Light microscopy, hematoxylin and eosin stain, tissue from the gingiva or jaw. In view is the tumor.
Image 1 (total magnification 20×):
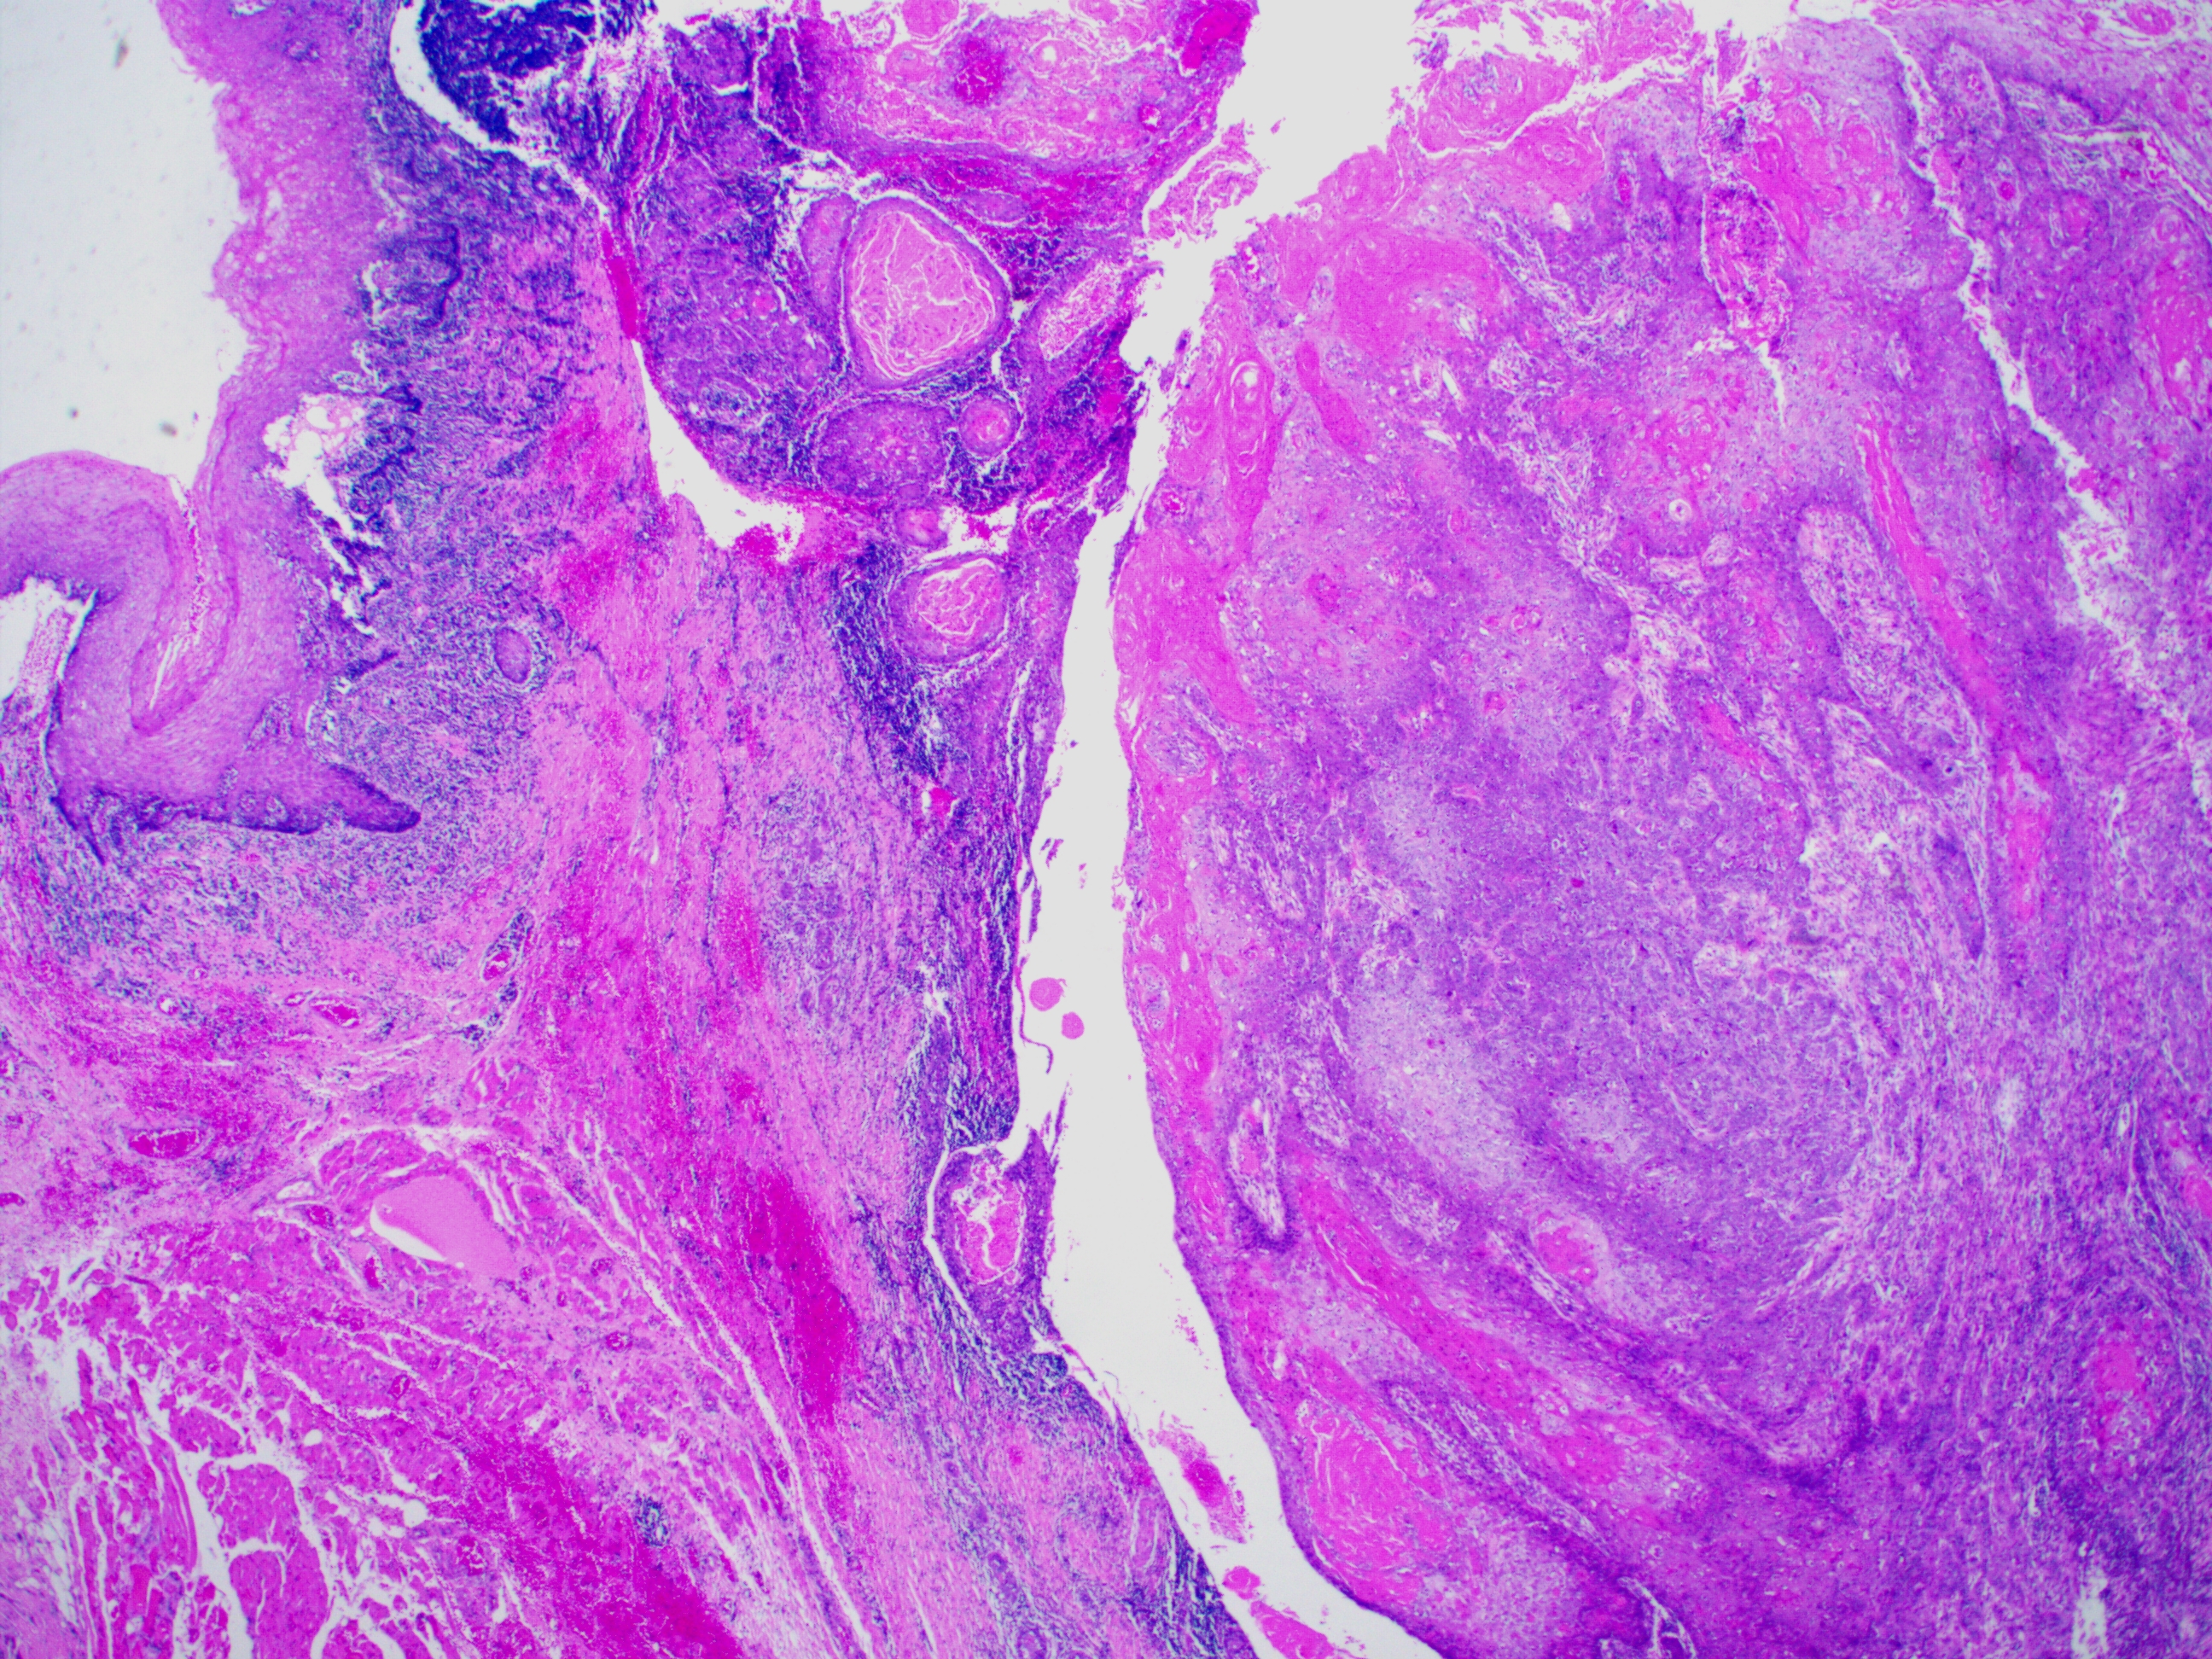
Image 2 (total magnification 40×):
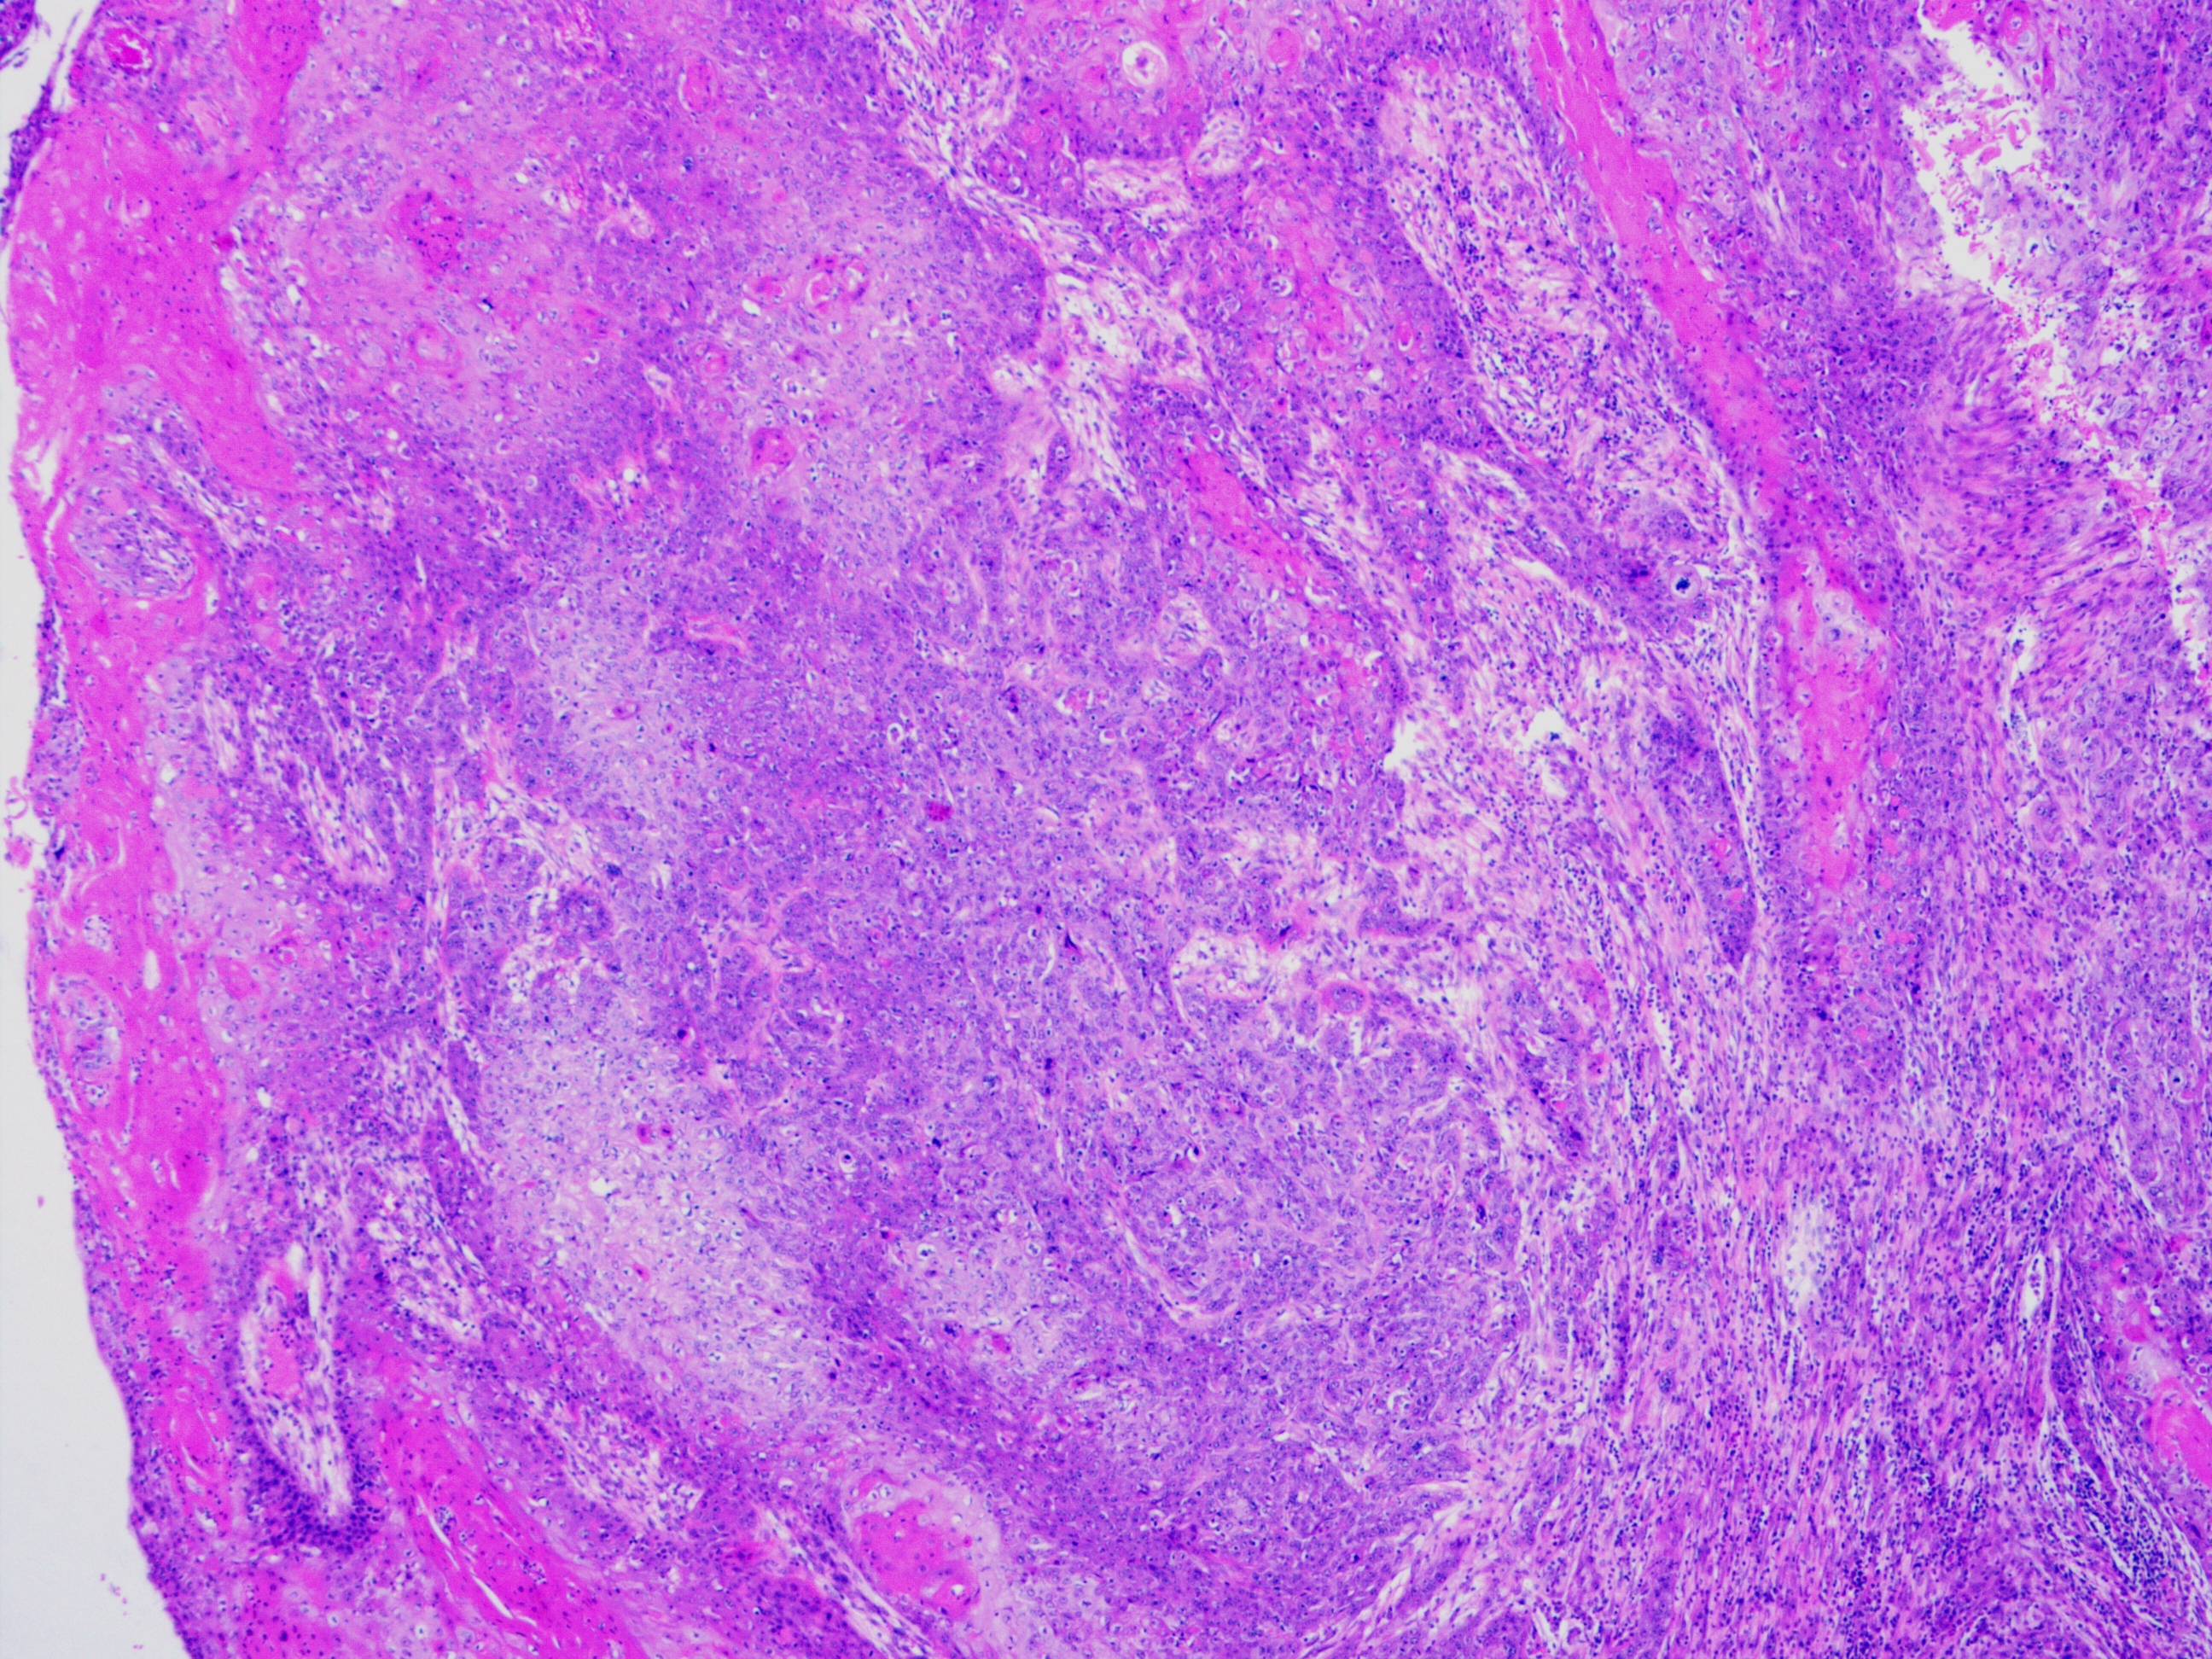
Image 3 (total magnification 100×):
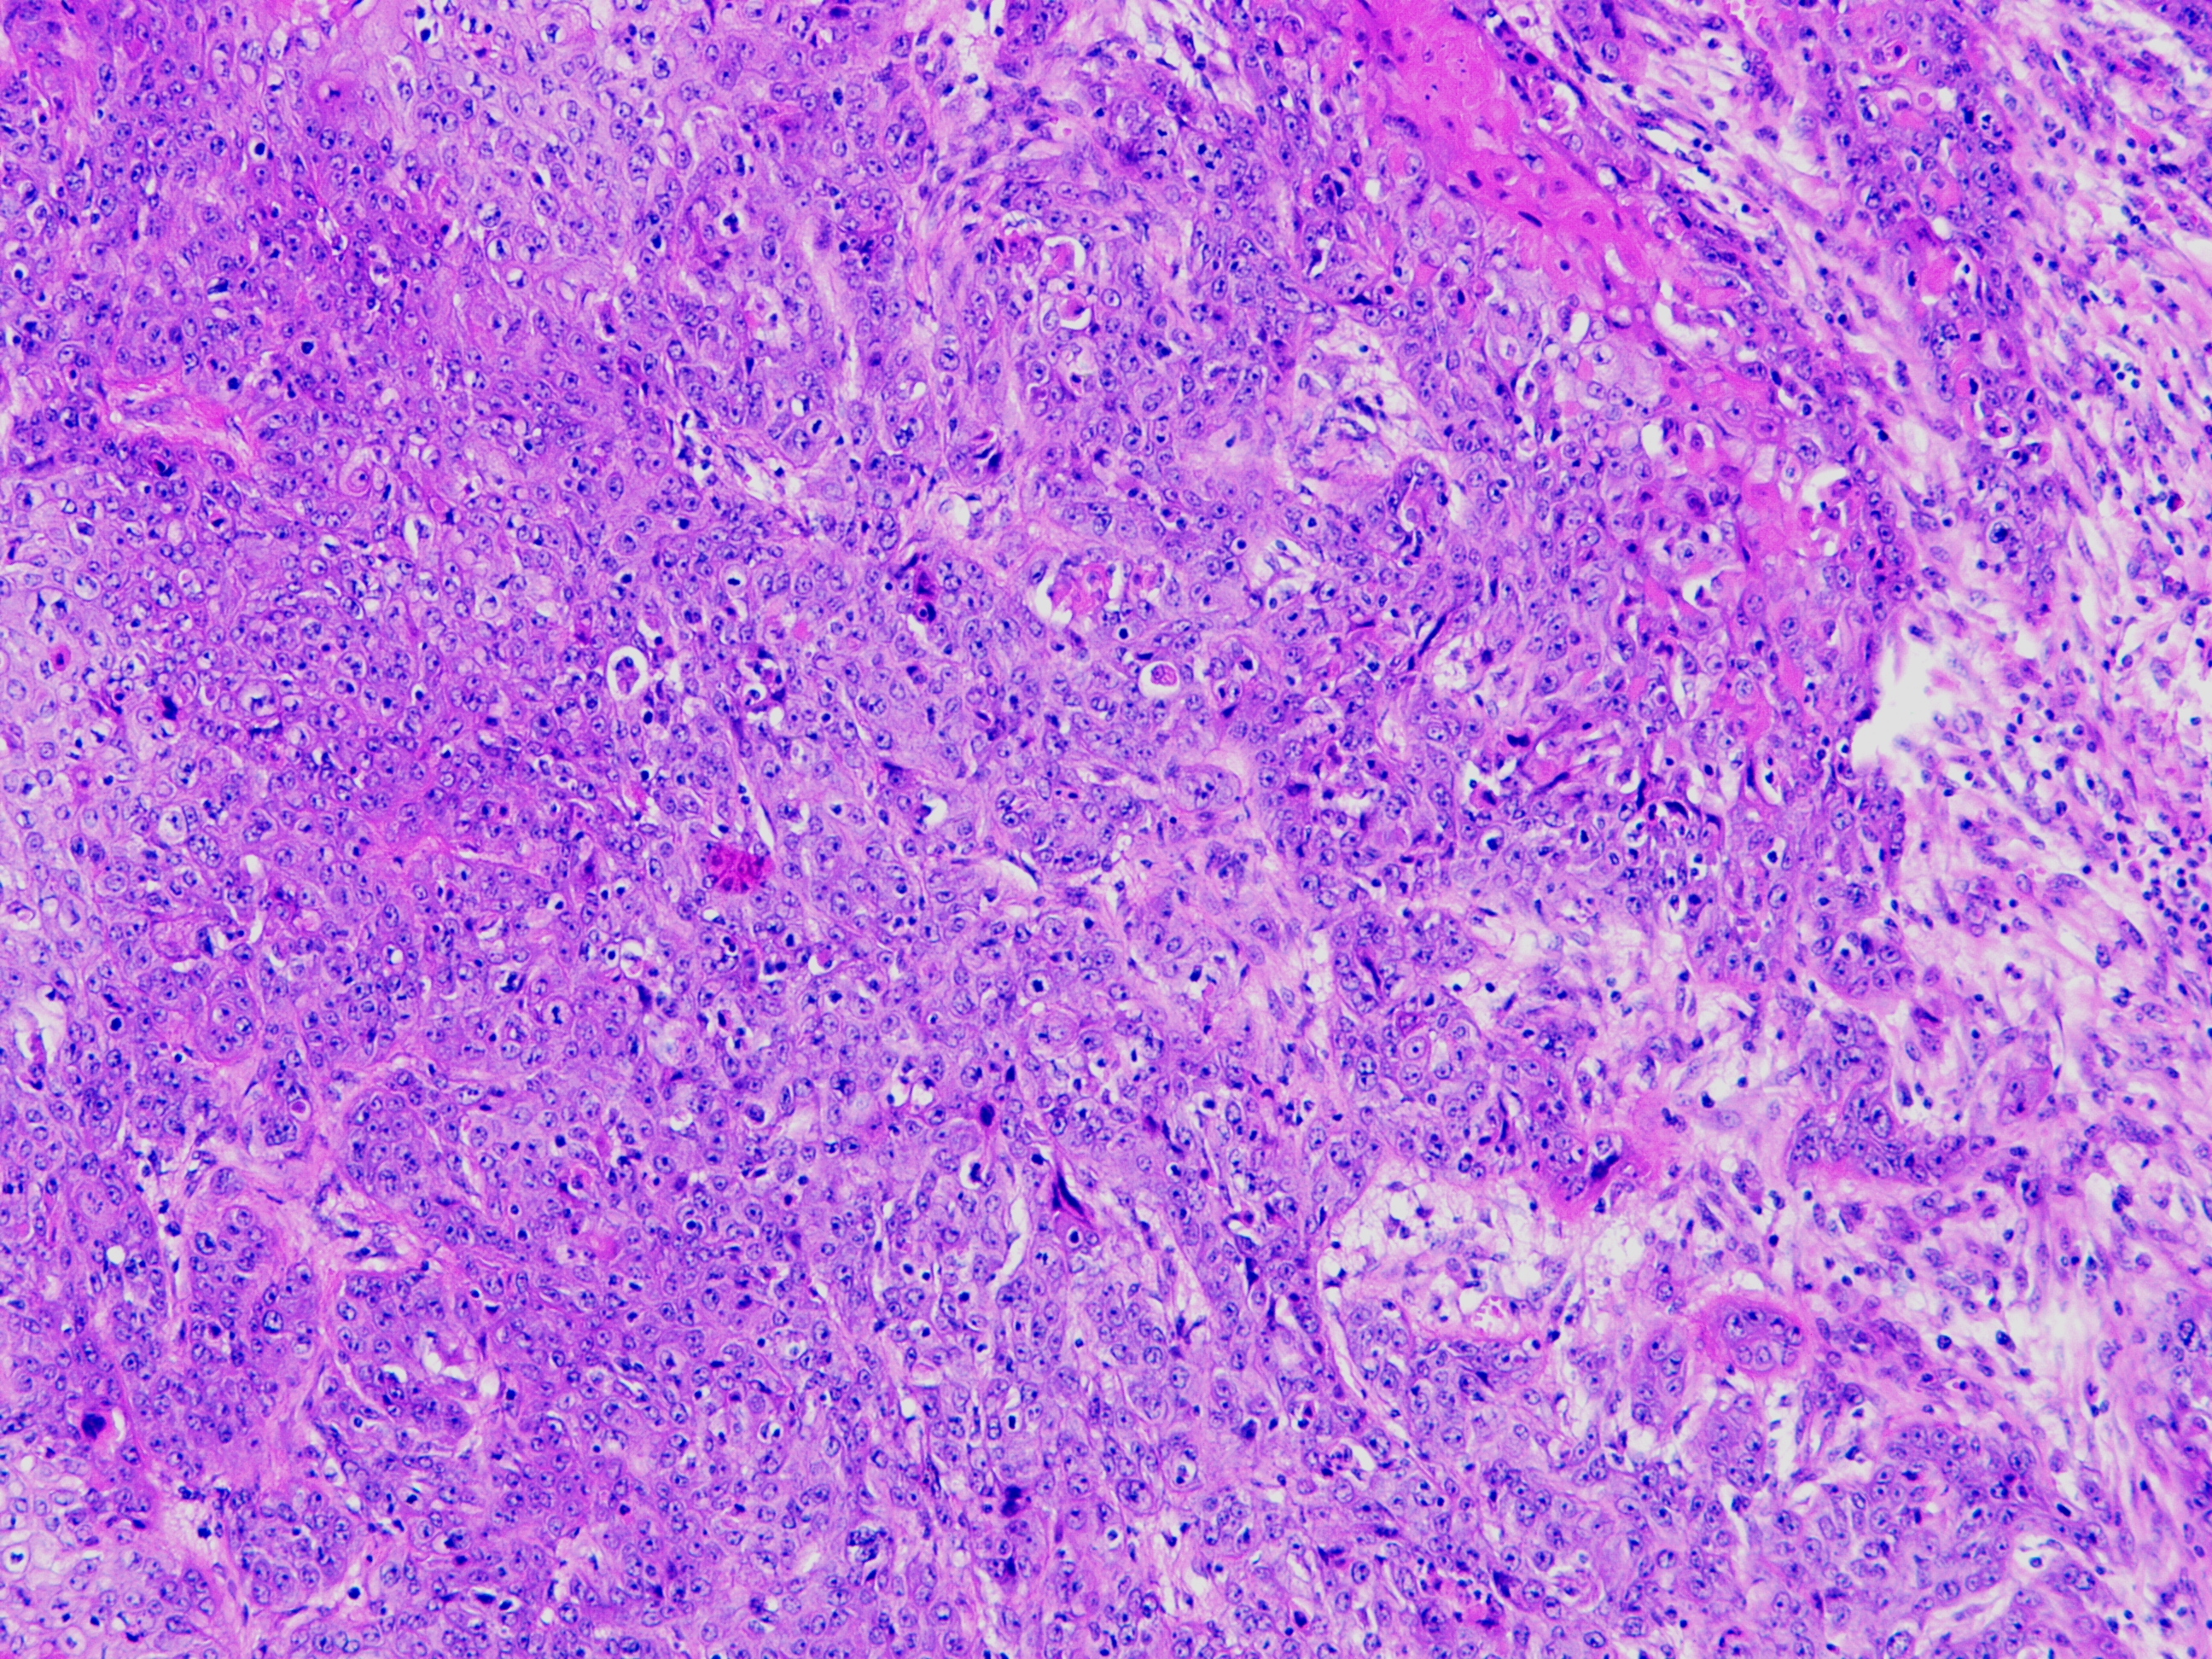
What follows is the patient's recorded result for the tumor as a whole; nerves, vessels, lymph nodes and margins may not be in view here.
Diagnosis: squamous cell carcinoma
Differentiation: moderately differentiated
Perineural invasion (PNI): not recorded
Vascular invasion: not recorded
Metastasis to head and neck lymph nodes: recorded
Surgical margin: clear of tumor